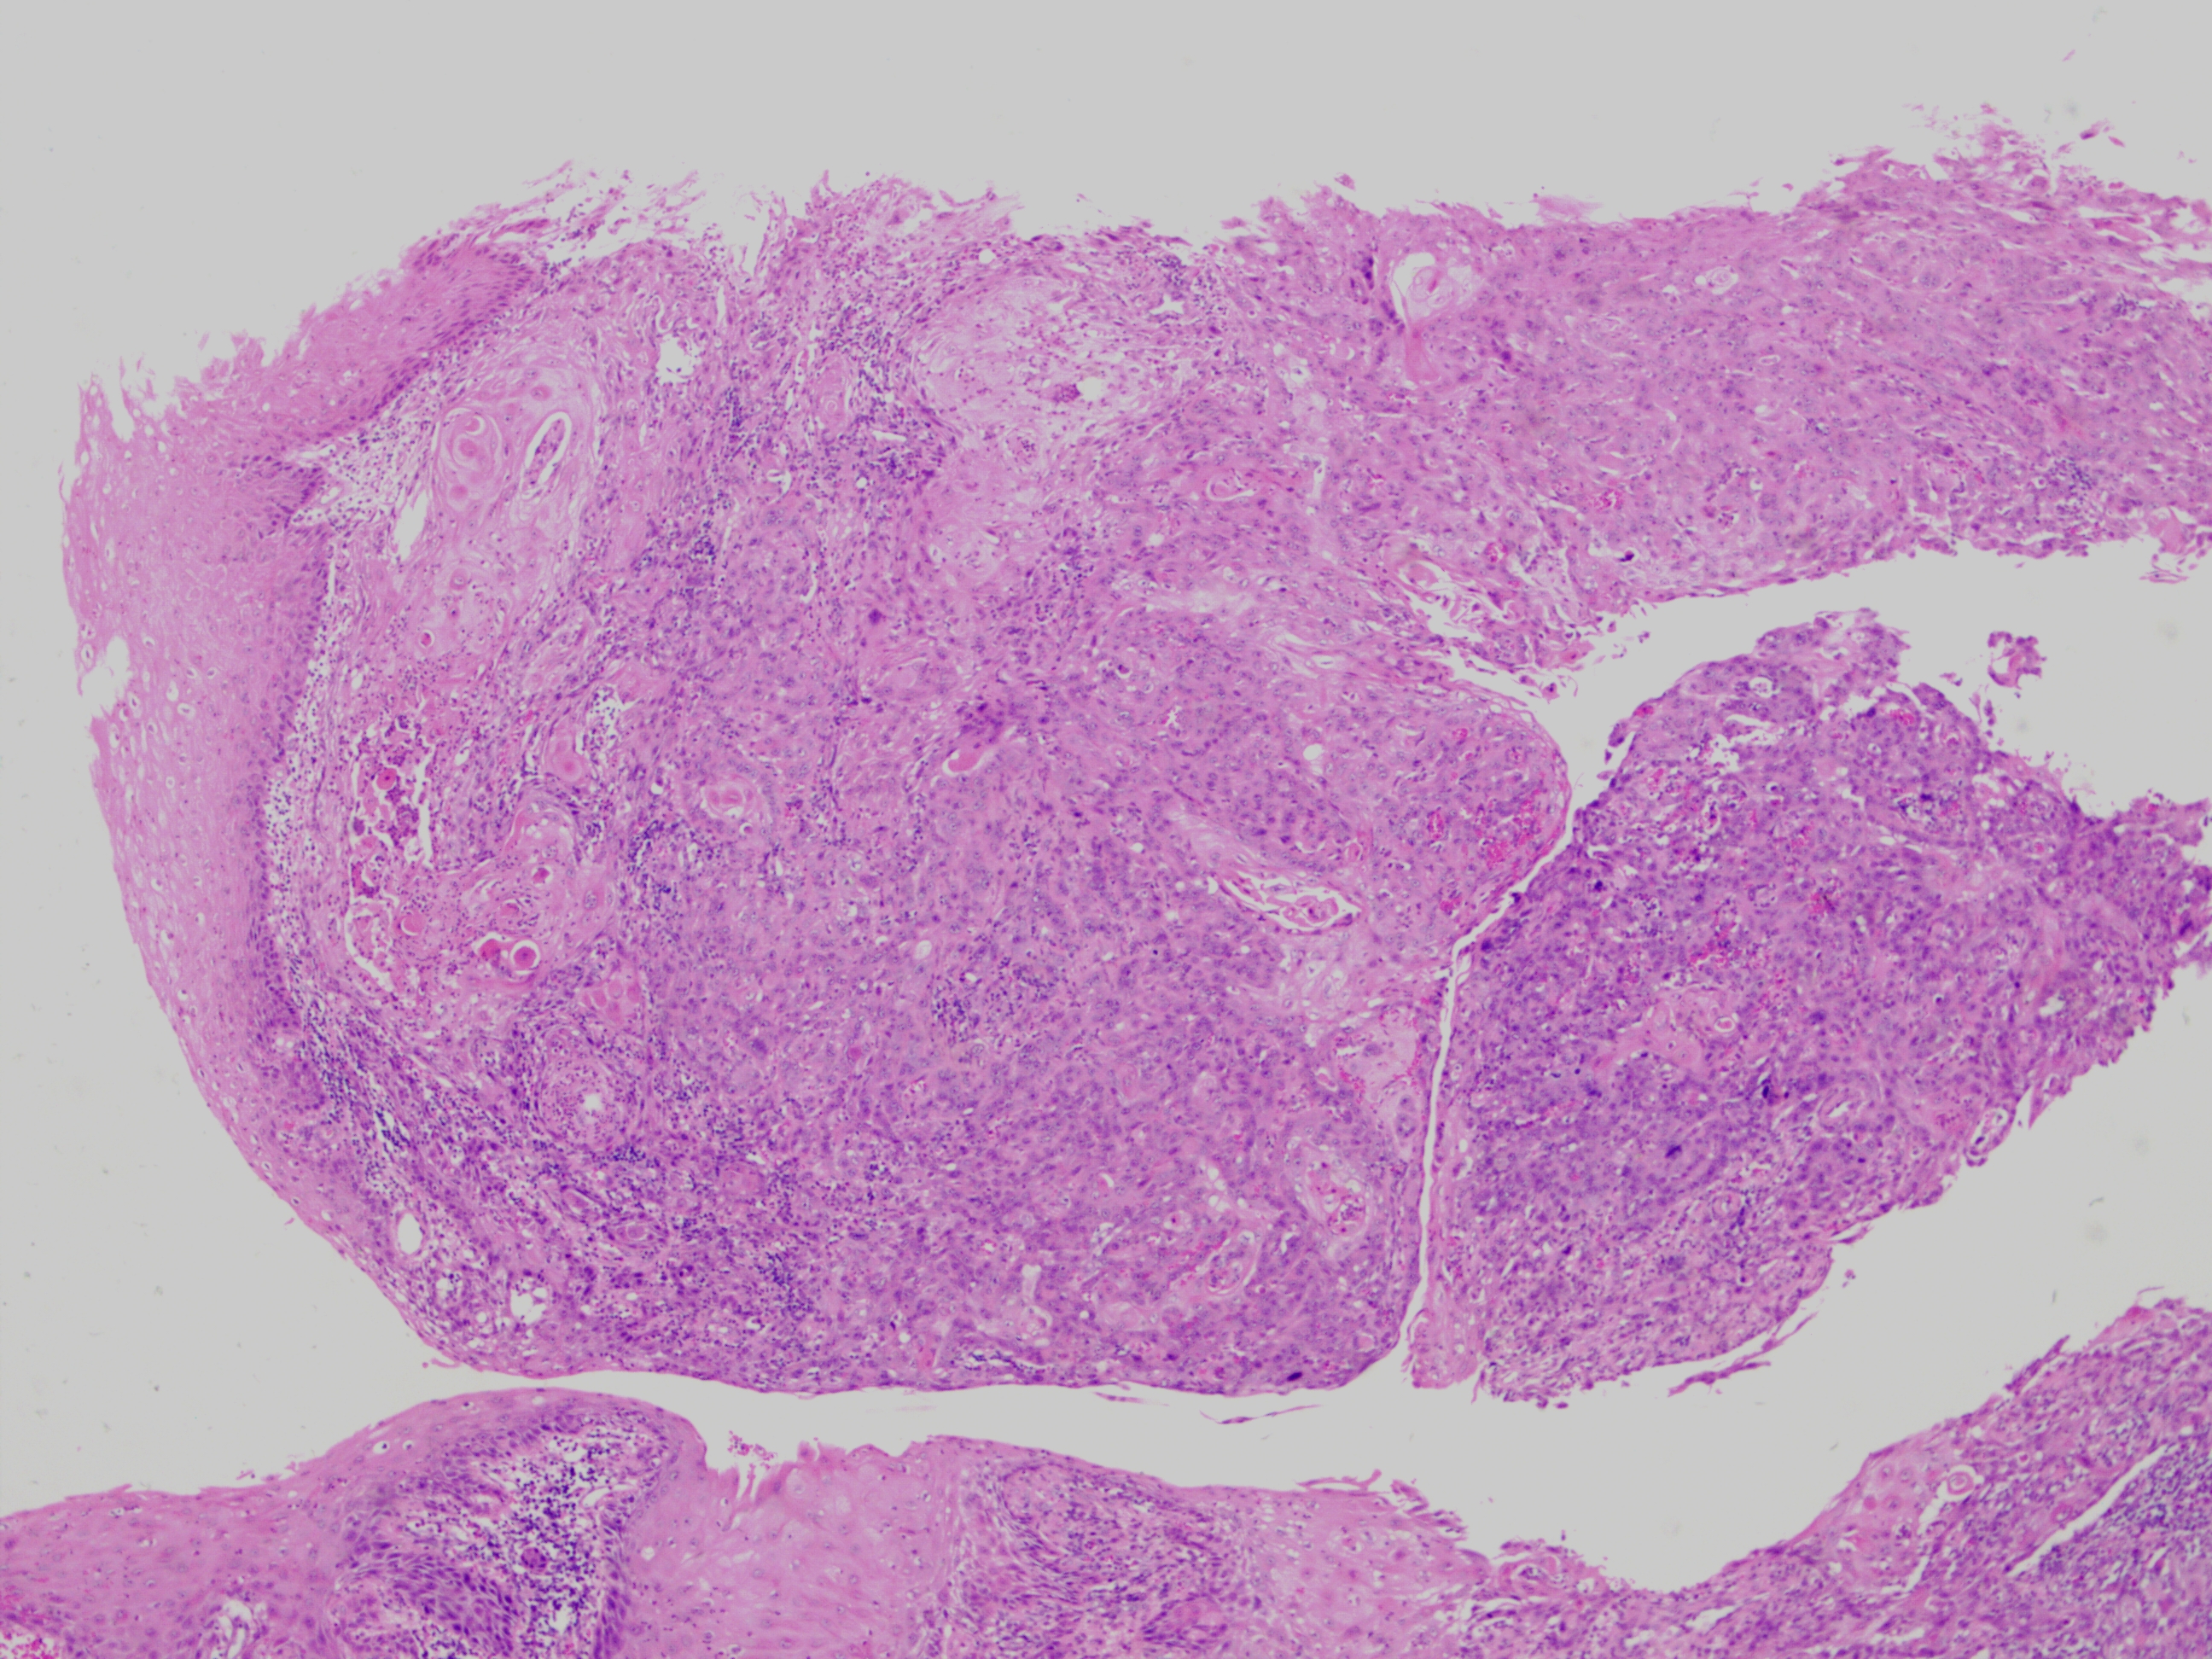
Figure 1. H&E, total magnification 40×.
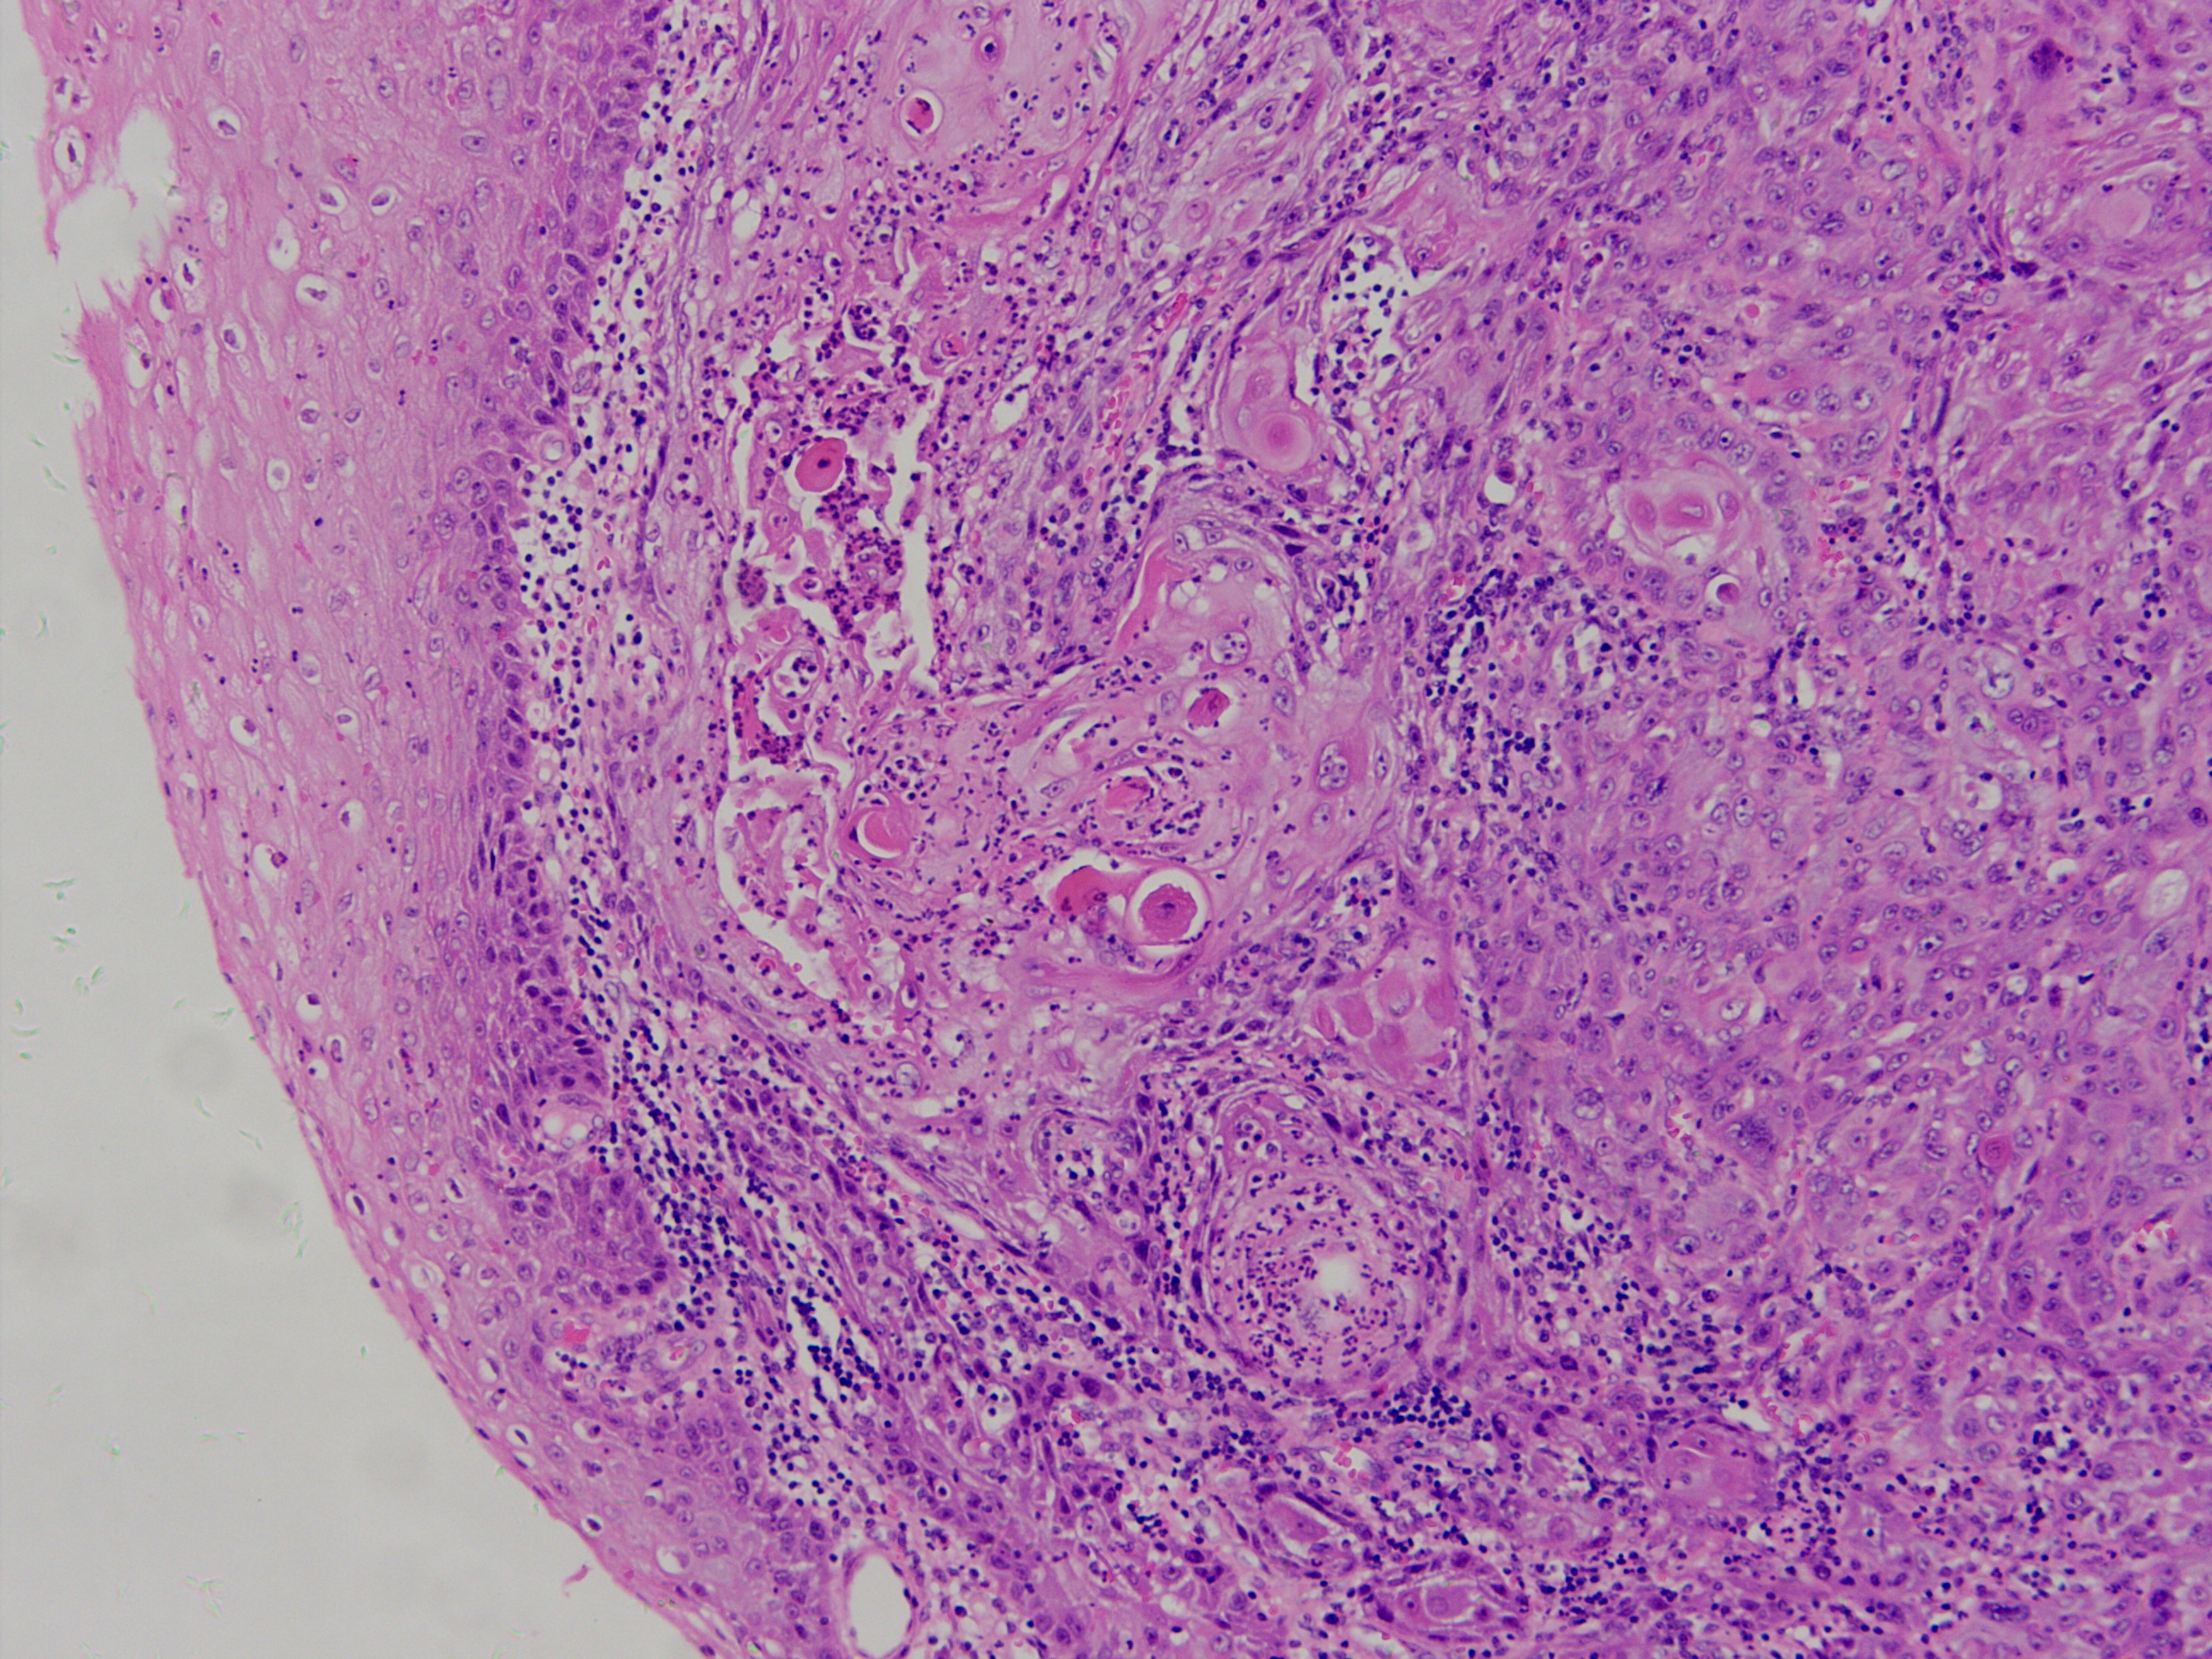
Figure 2. H&E, total magnification 100×.
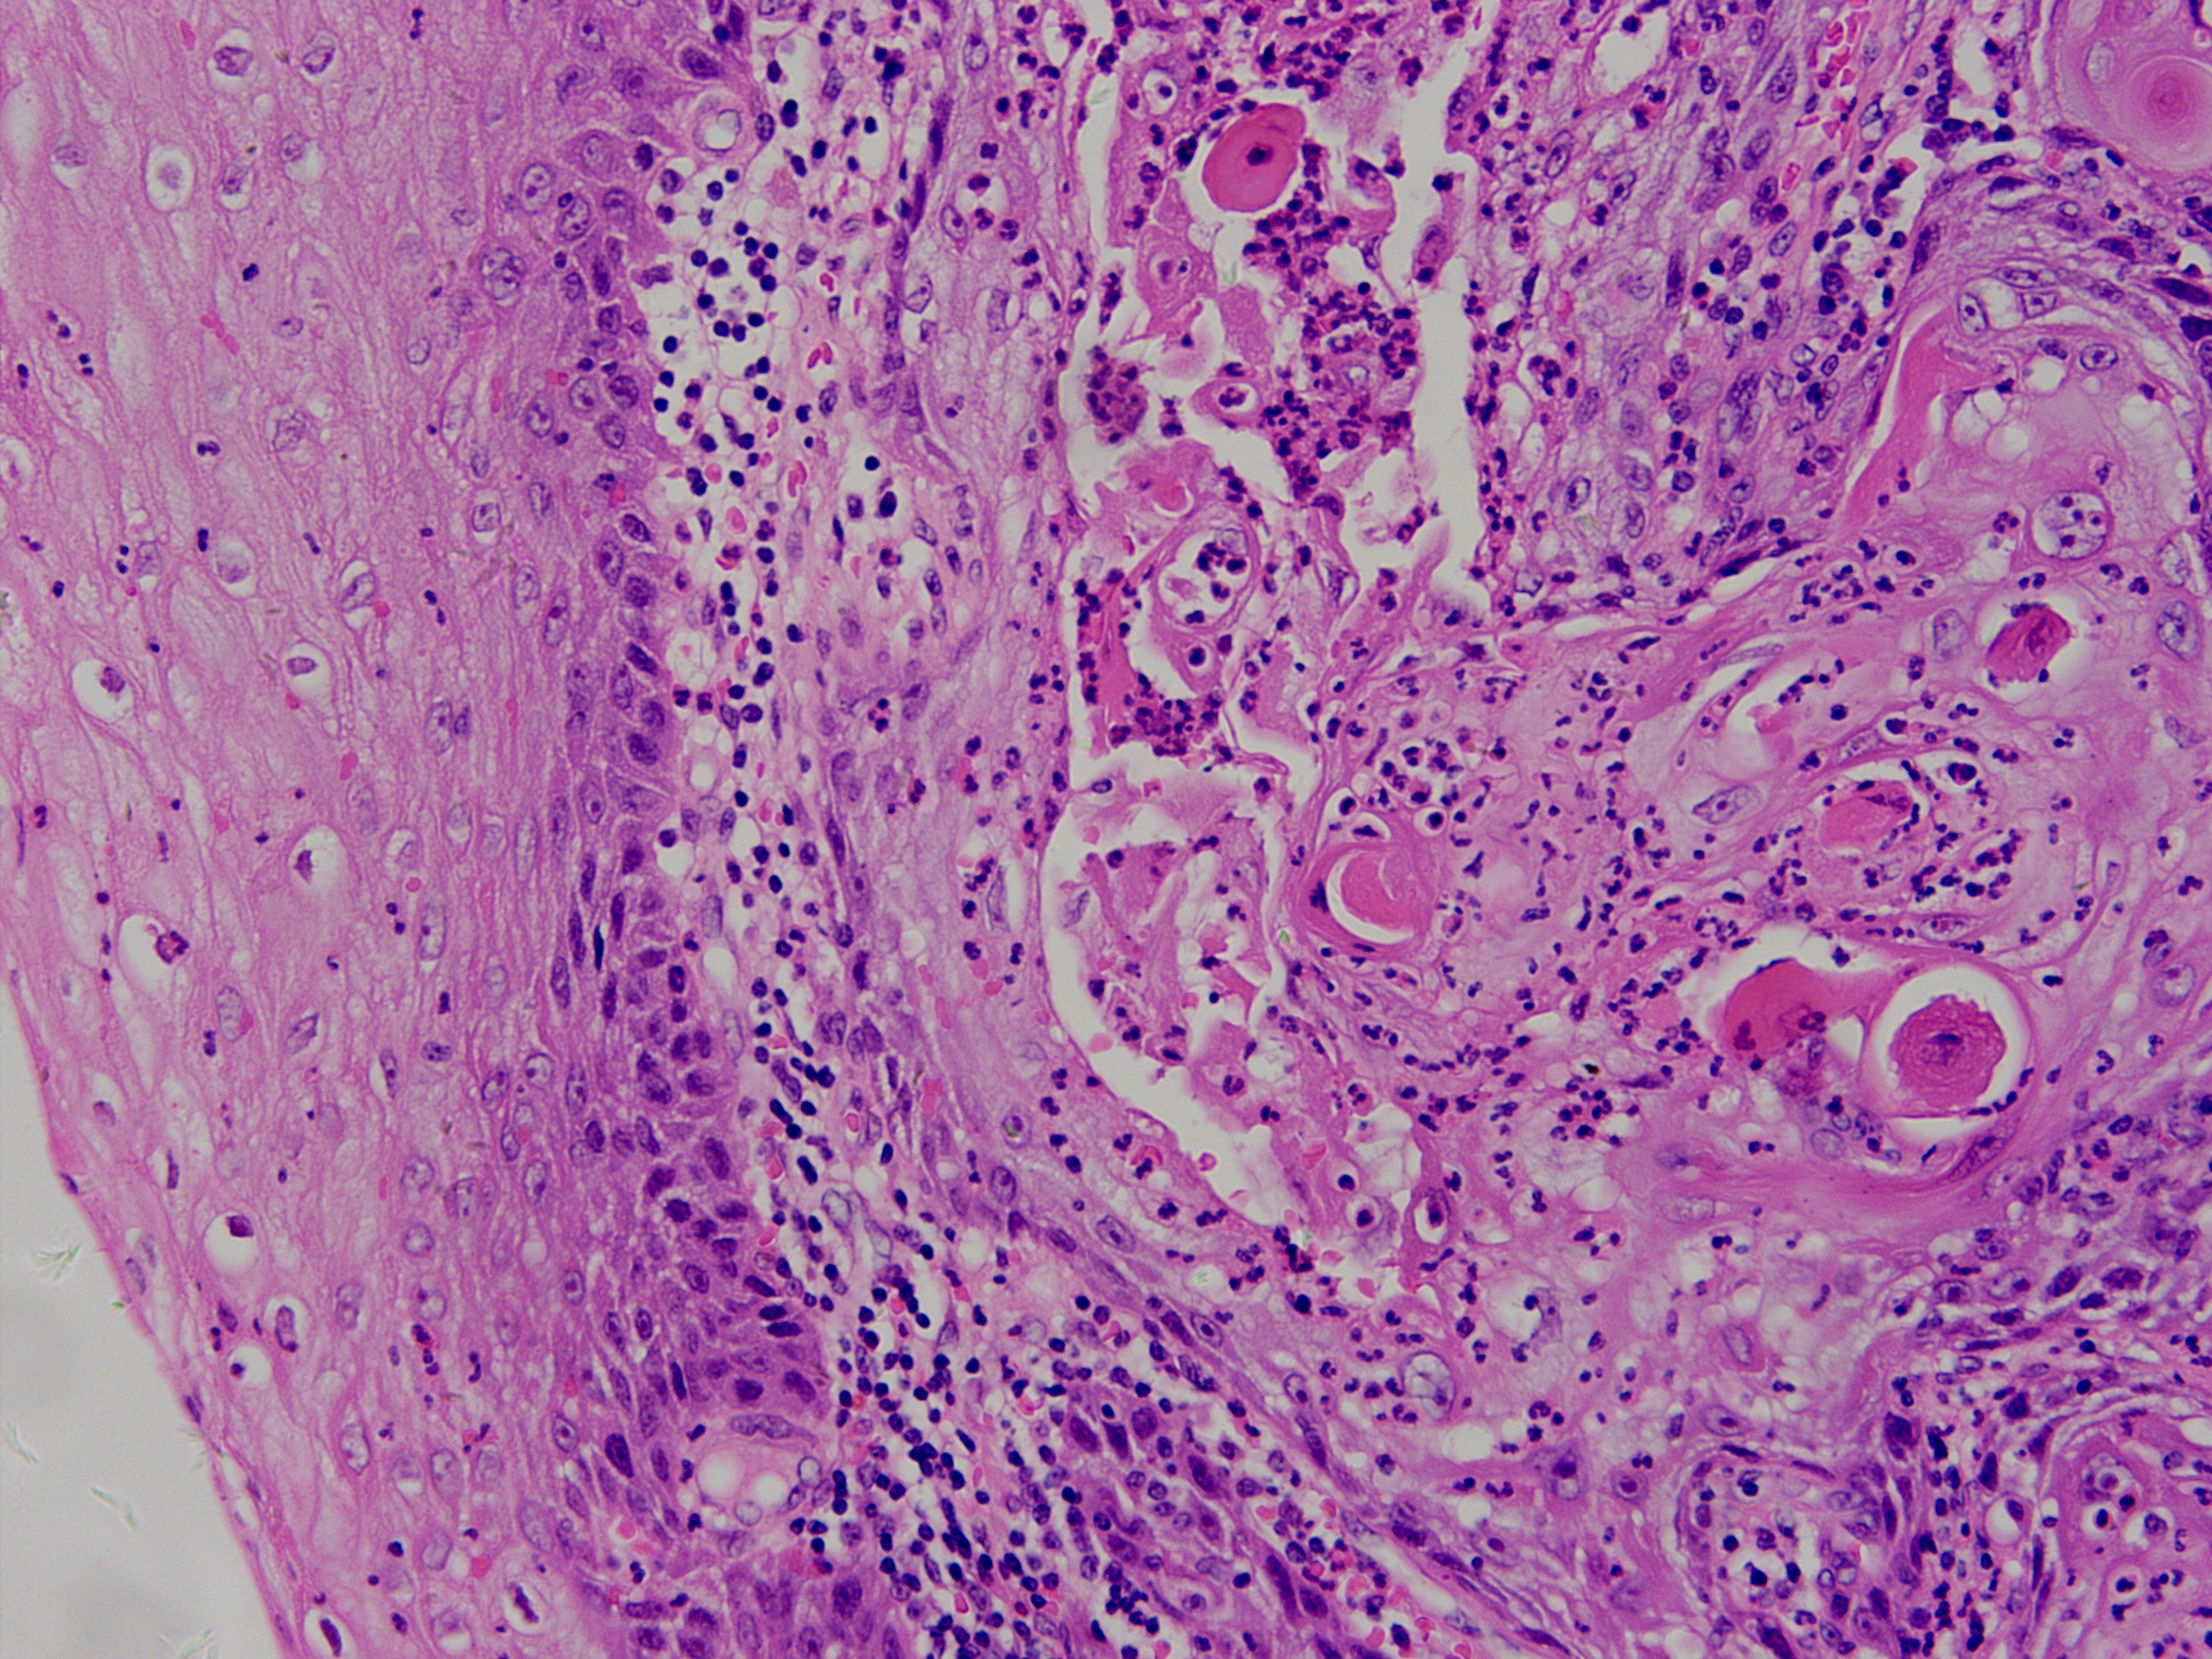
Figure 3. H&E, total magnification 200×.
Three views of one area: a lesion removed from the tongue, stained with H&E, showing the tumor.
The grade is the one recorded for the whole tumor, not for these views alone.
The tumor was diagnosed as moderately differentiated squamous cell carcinoma of the tongue.